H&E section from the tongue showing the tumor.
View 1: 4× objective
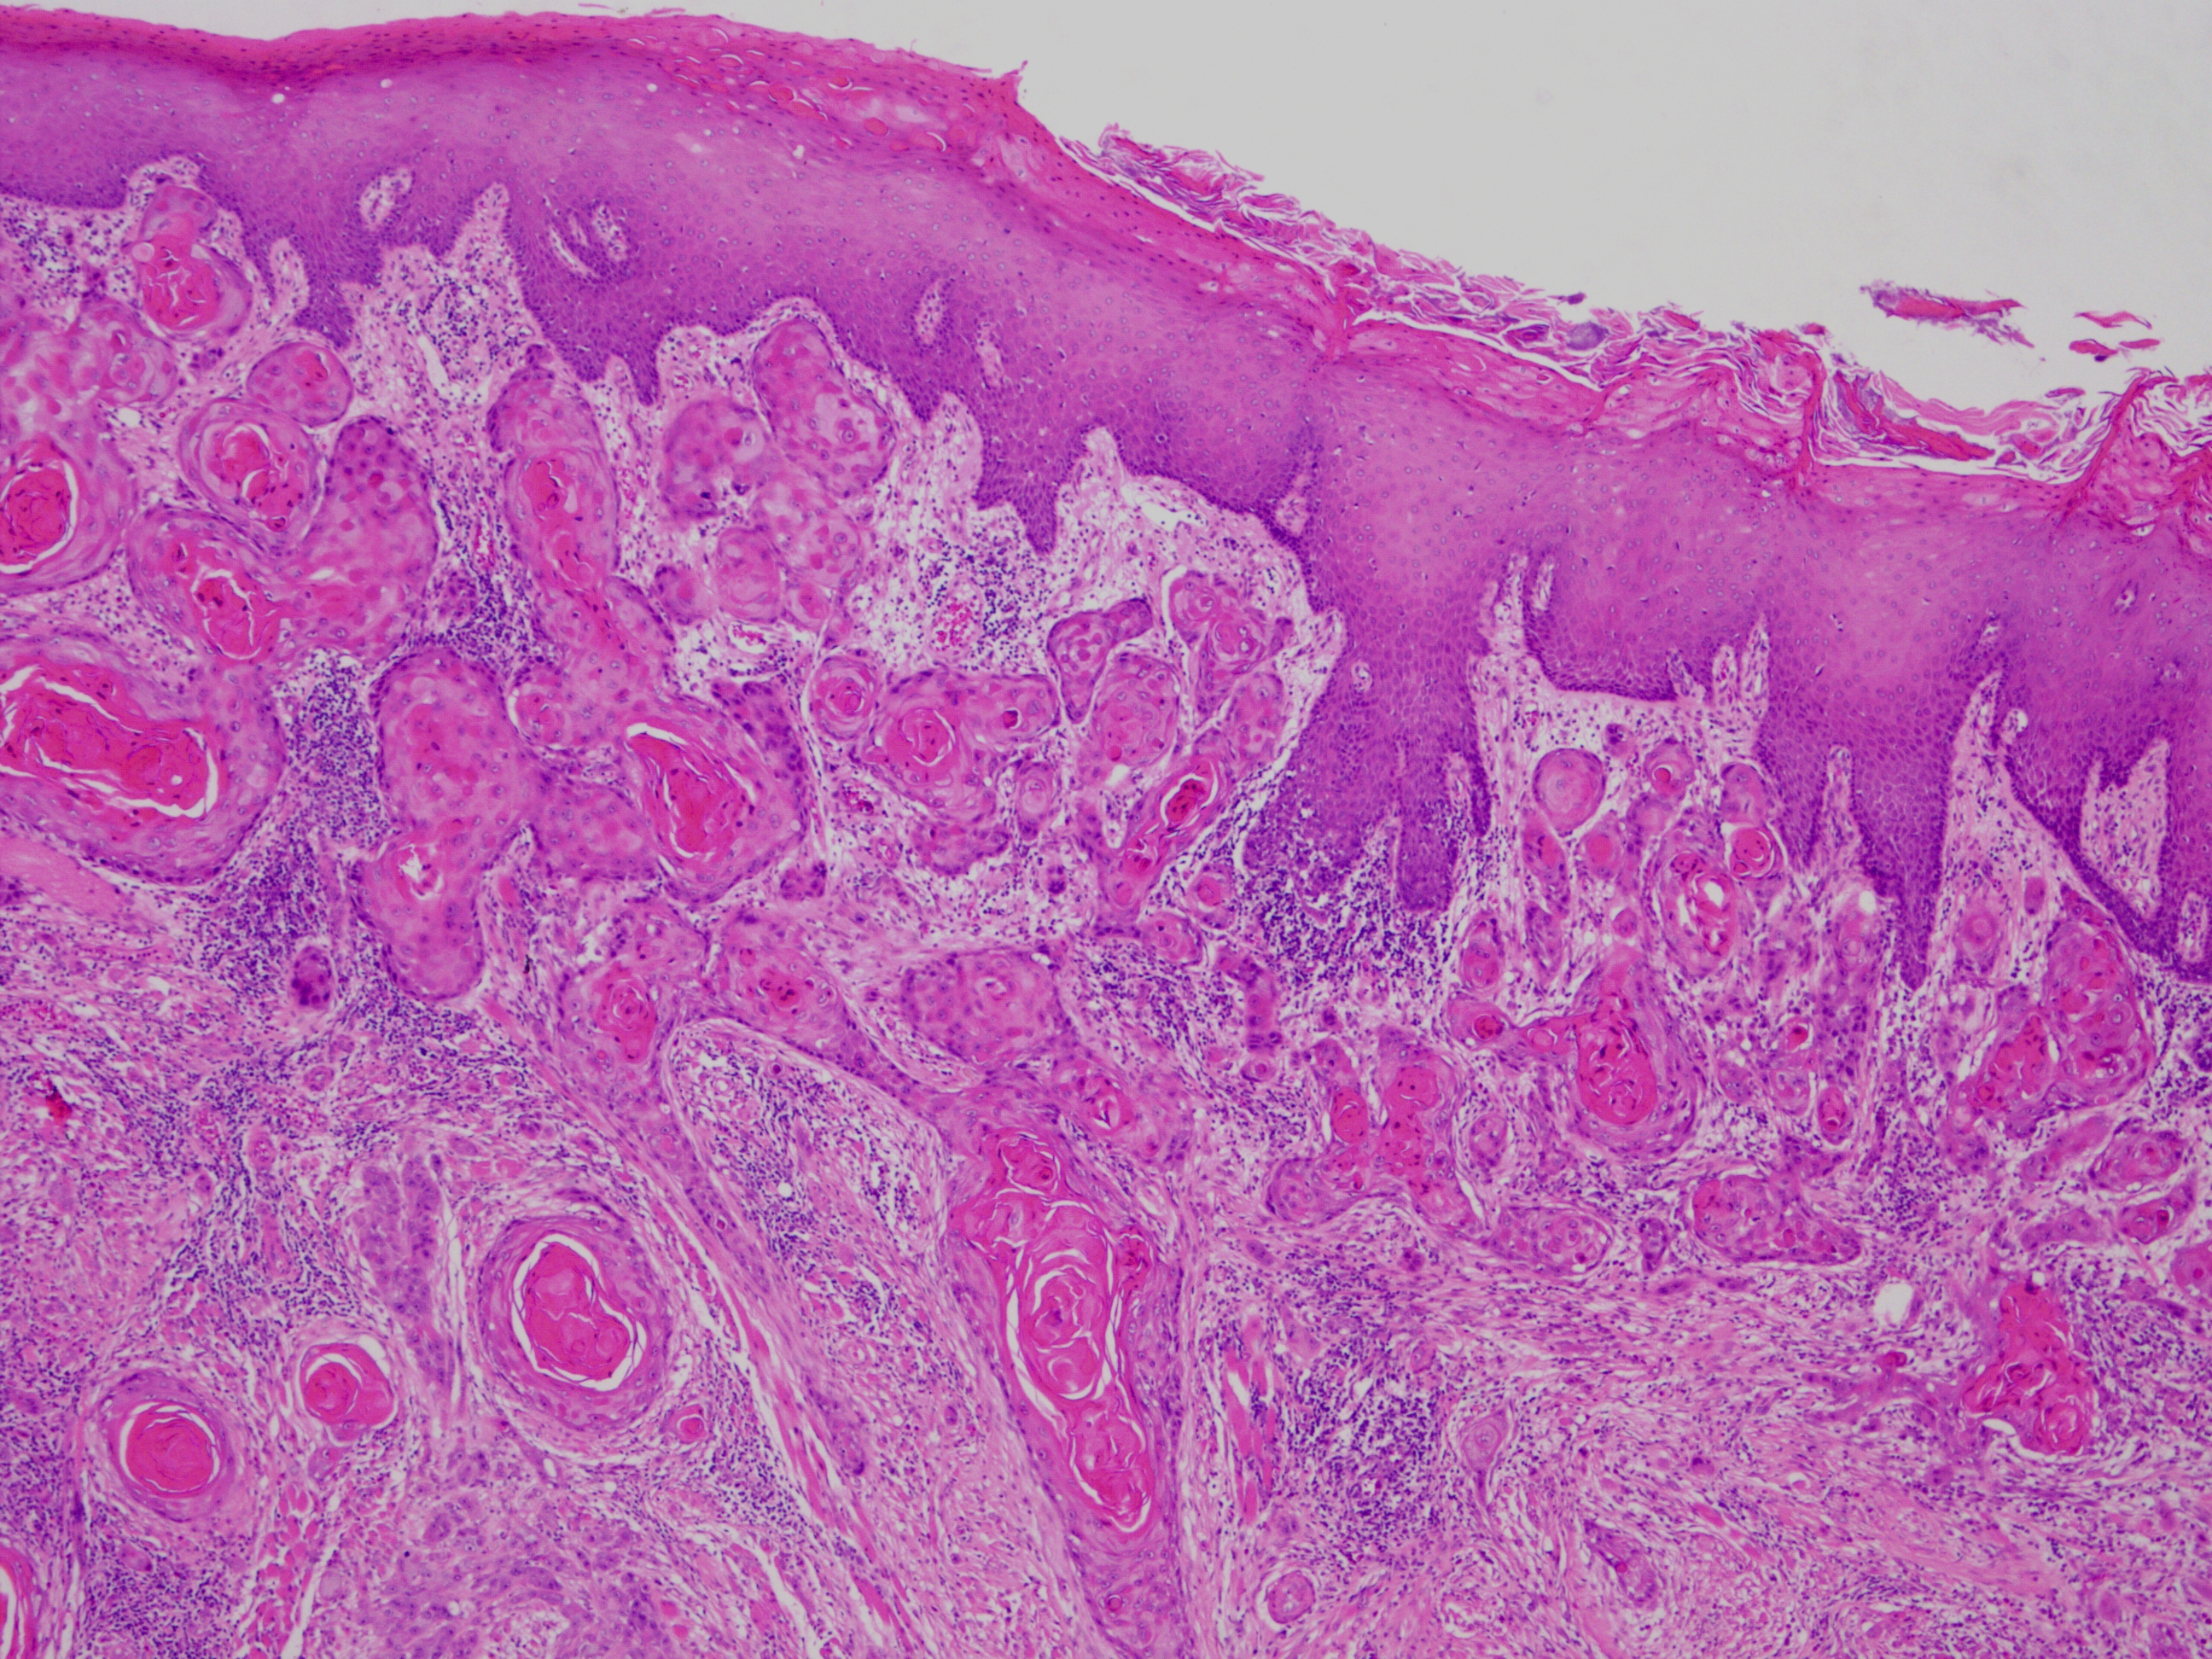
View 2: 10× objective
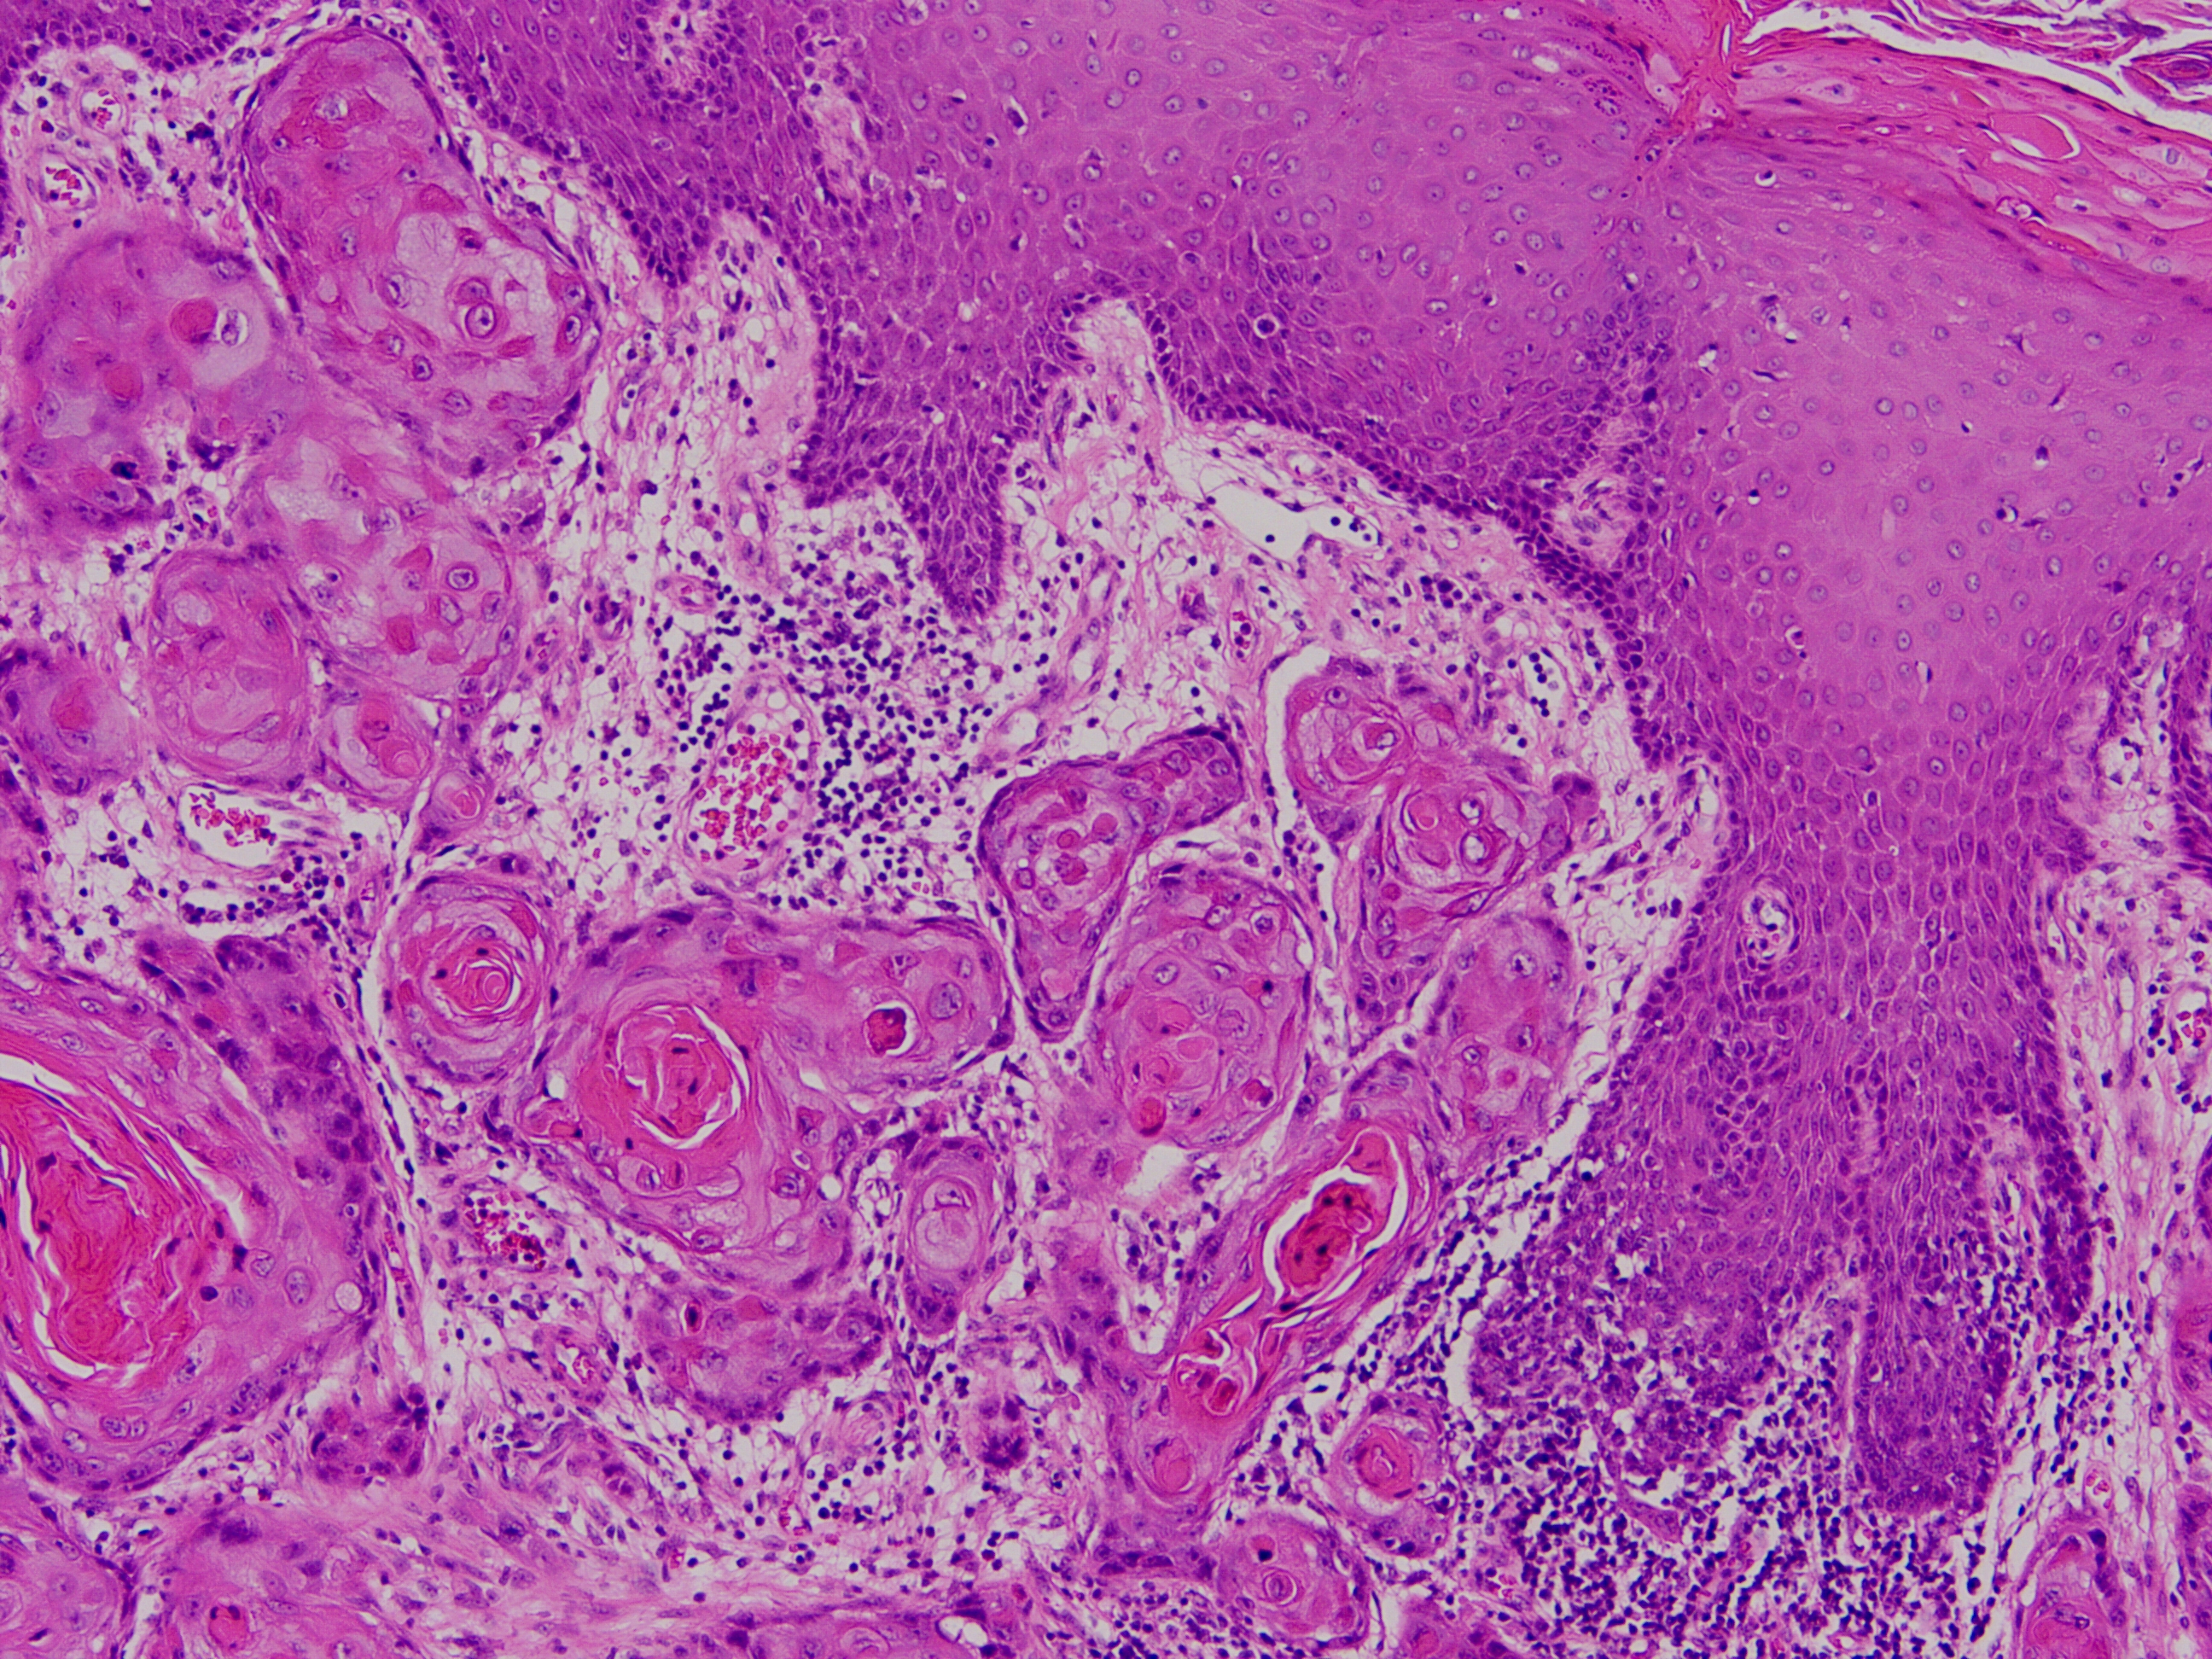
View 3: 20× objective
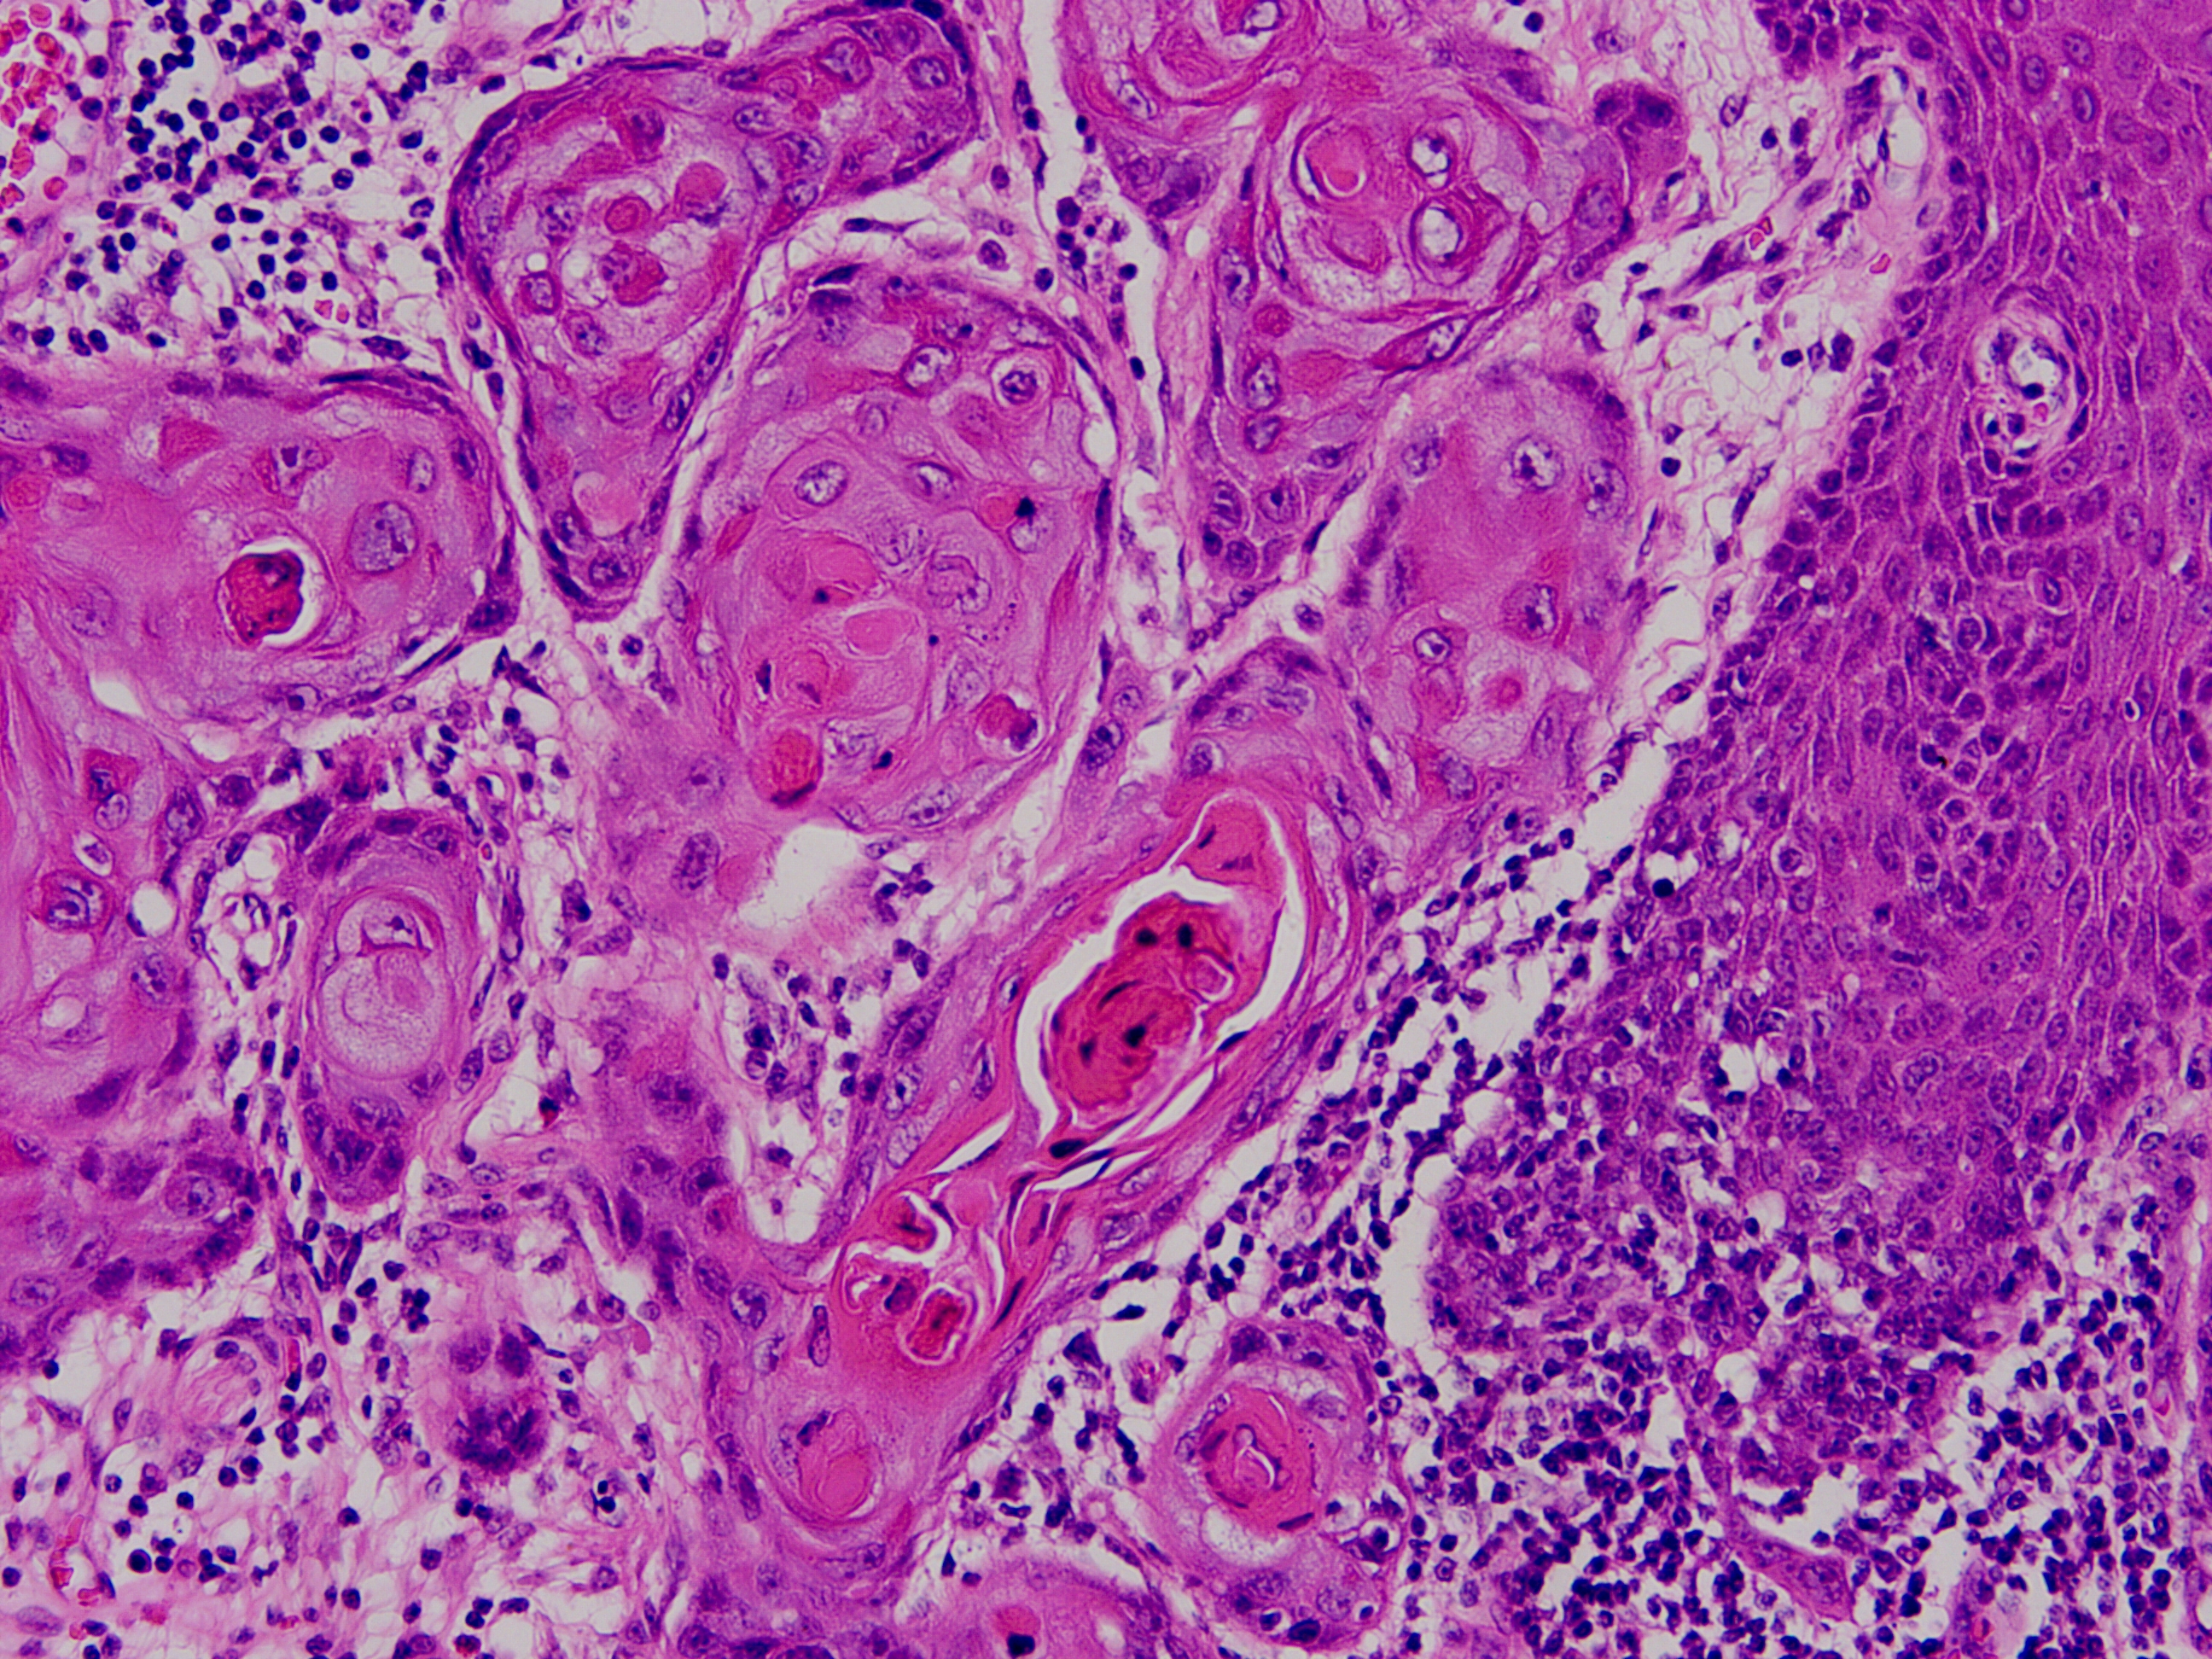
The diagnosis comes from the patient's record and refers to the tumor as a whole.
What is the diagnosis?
Squamous cell carcinoma.